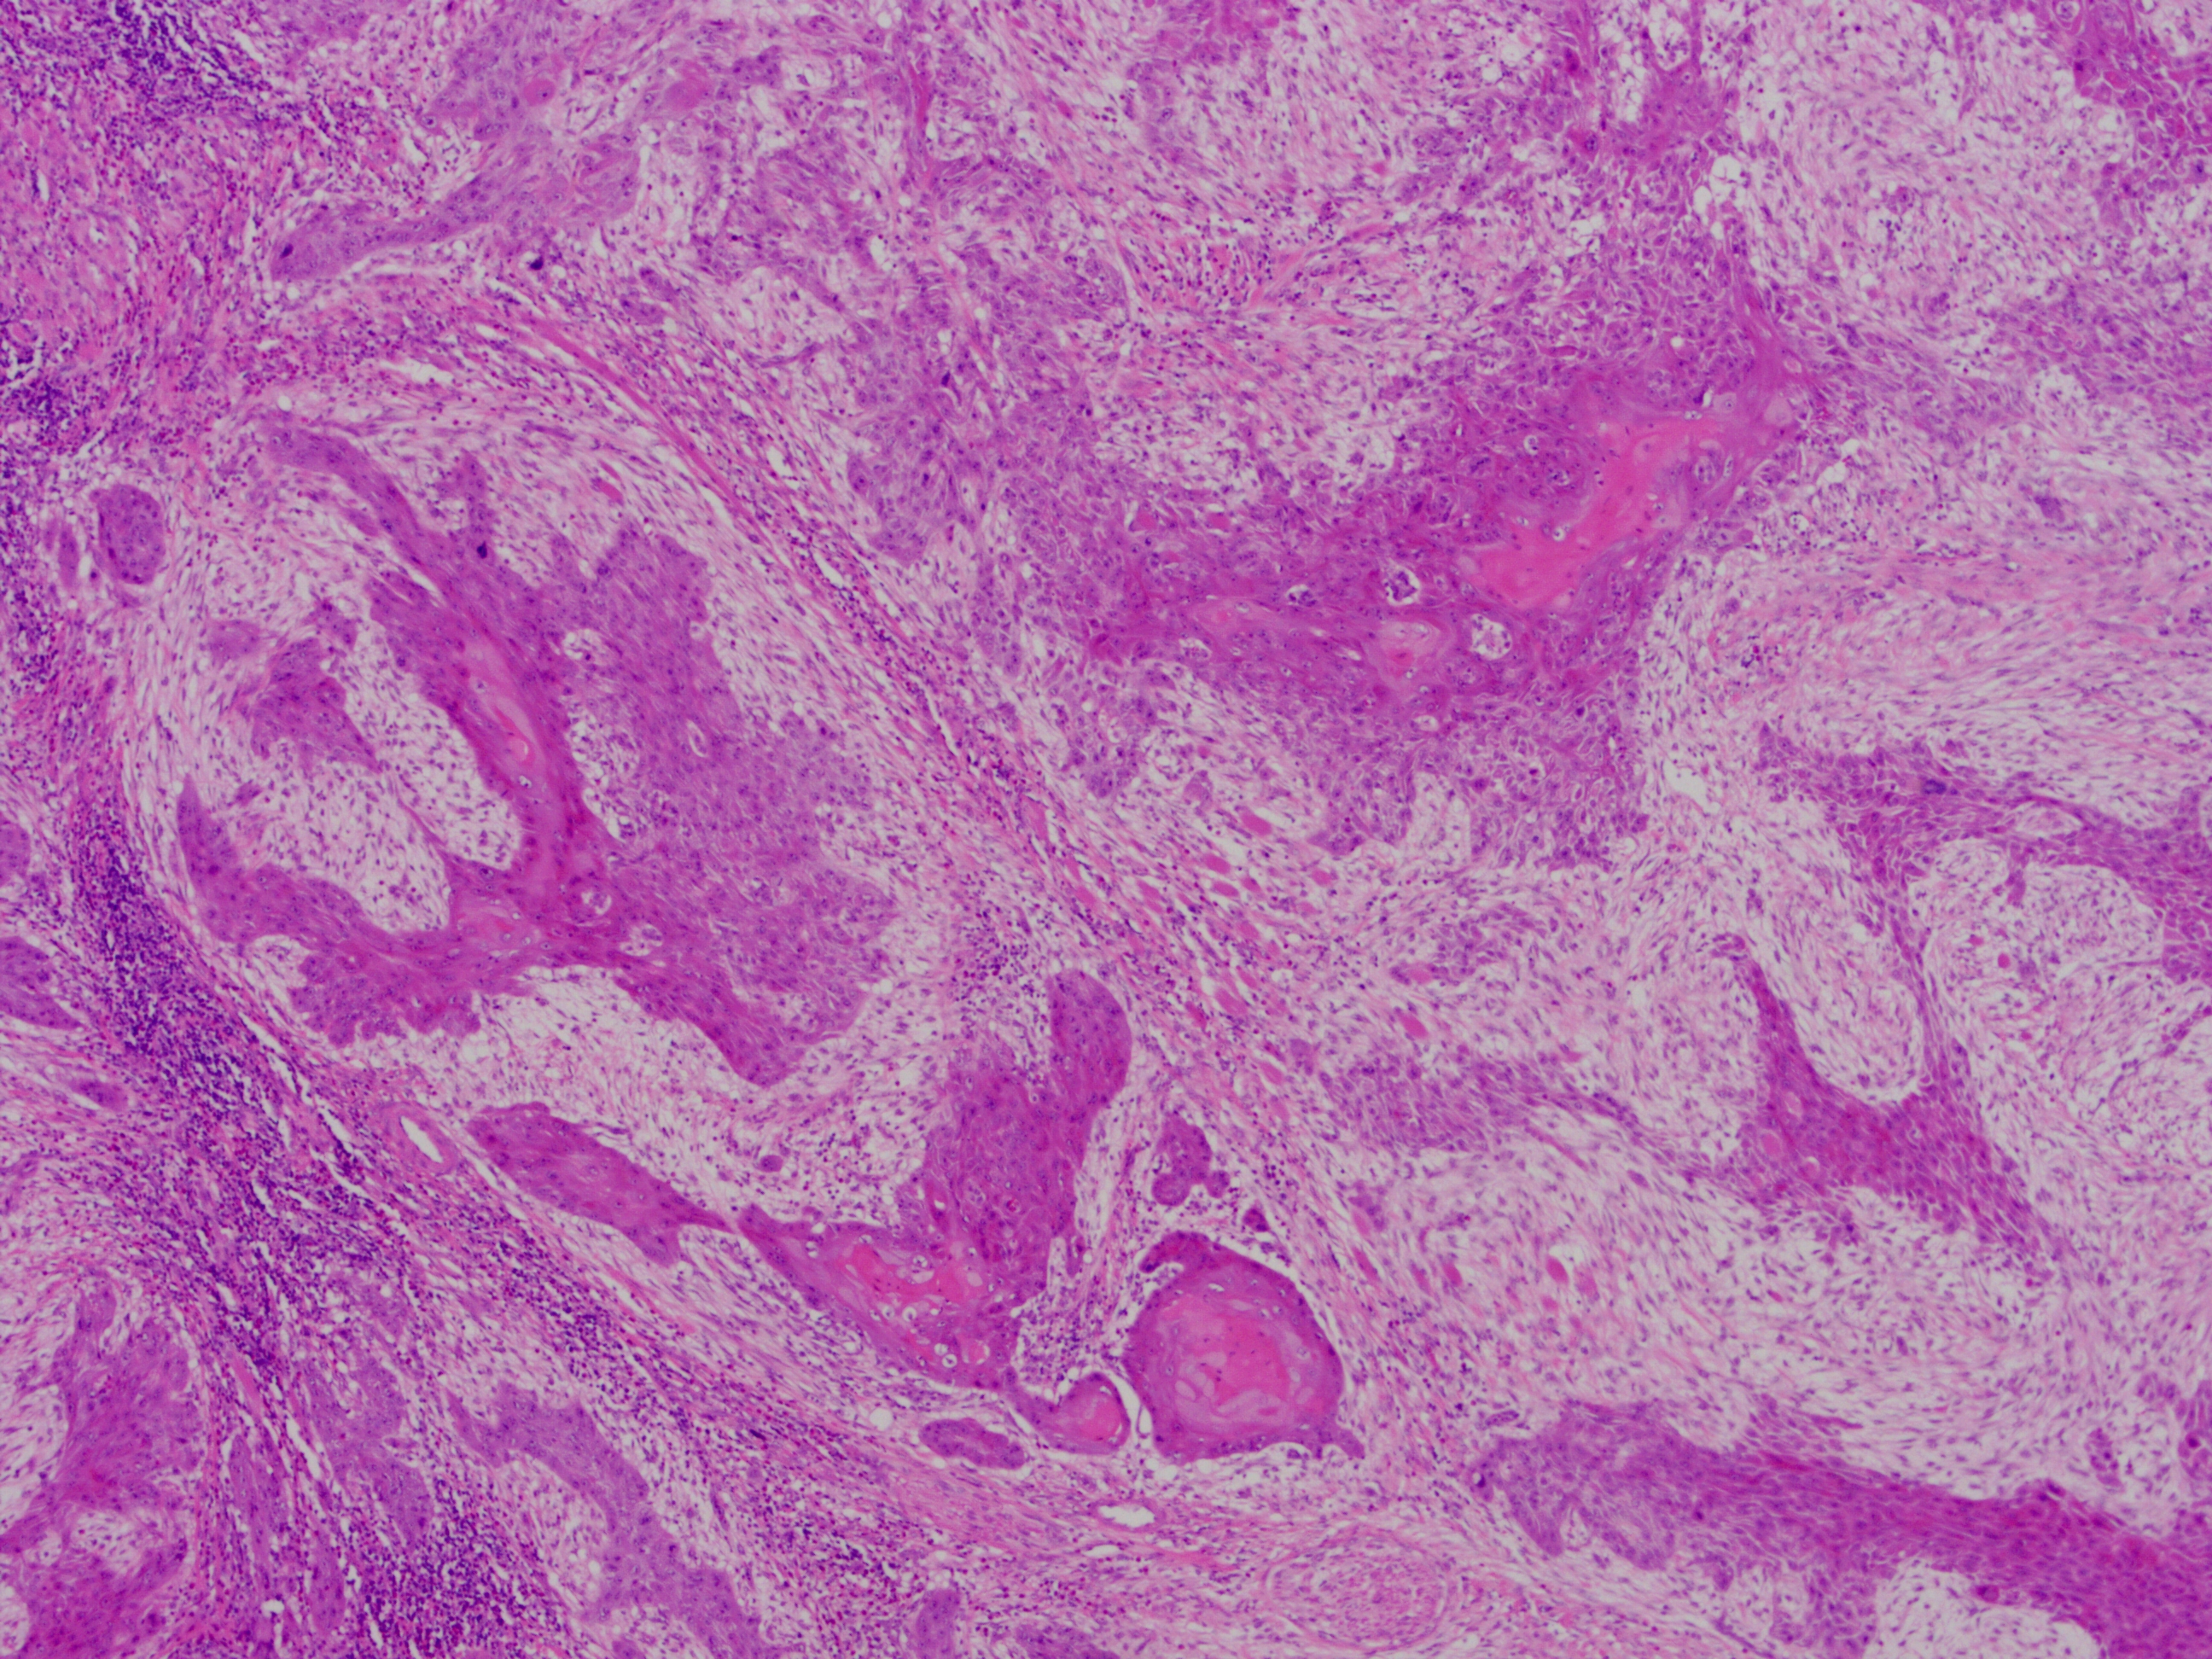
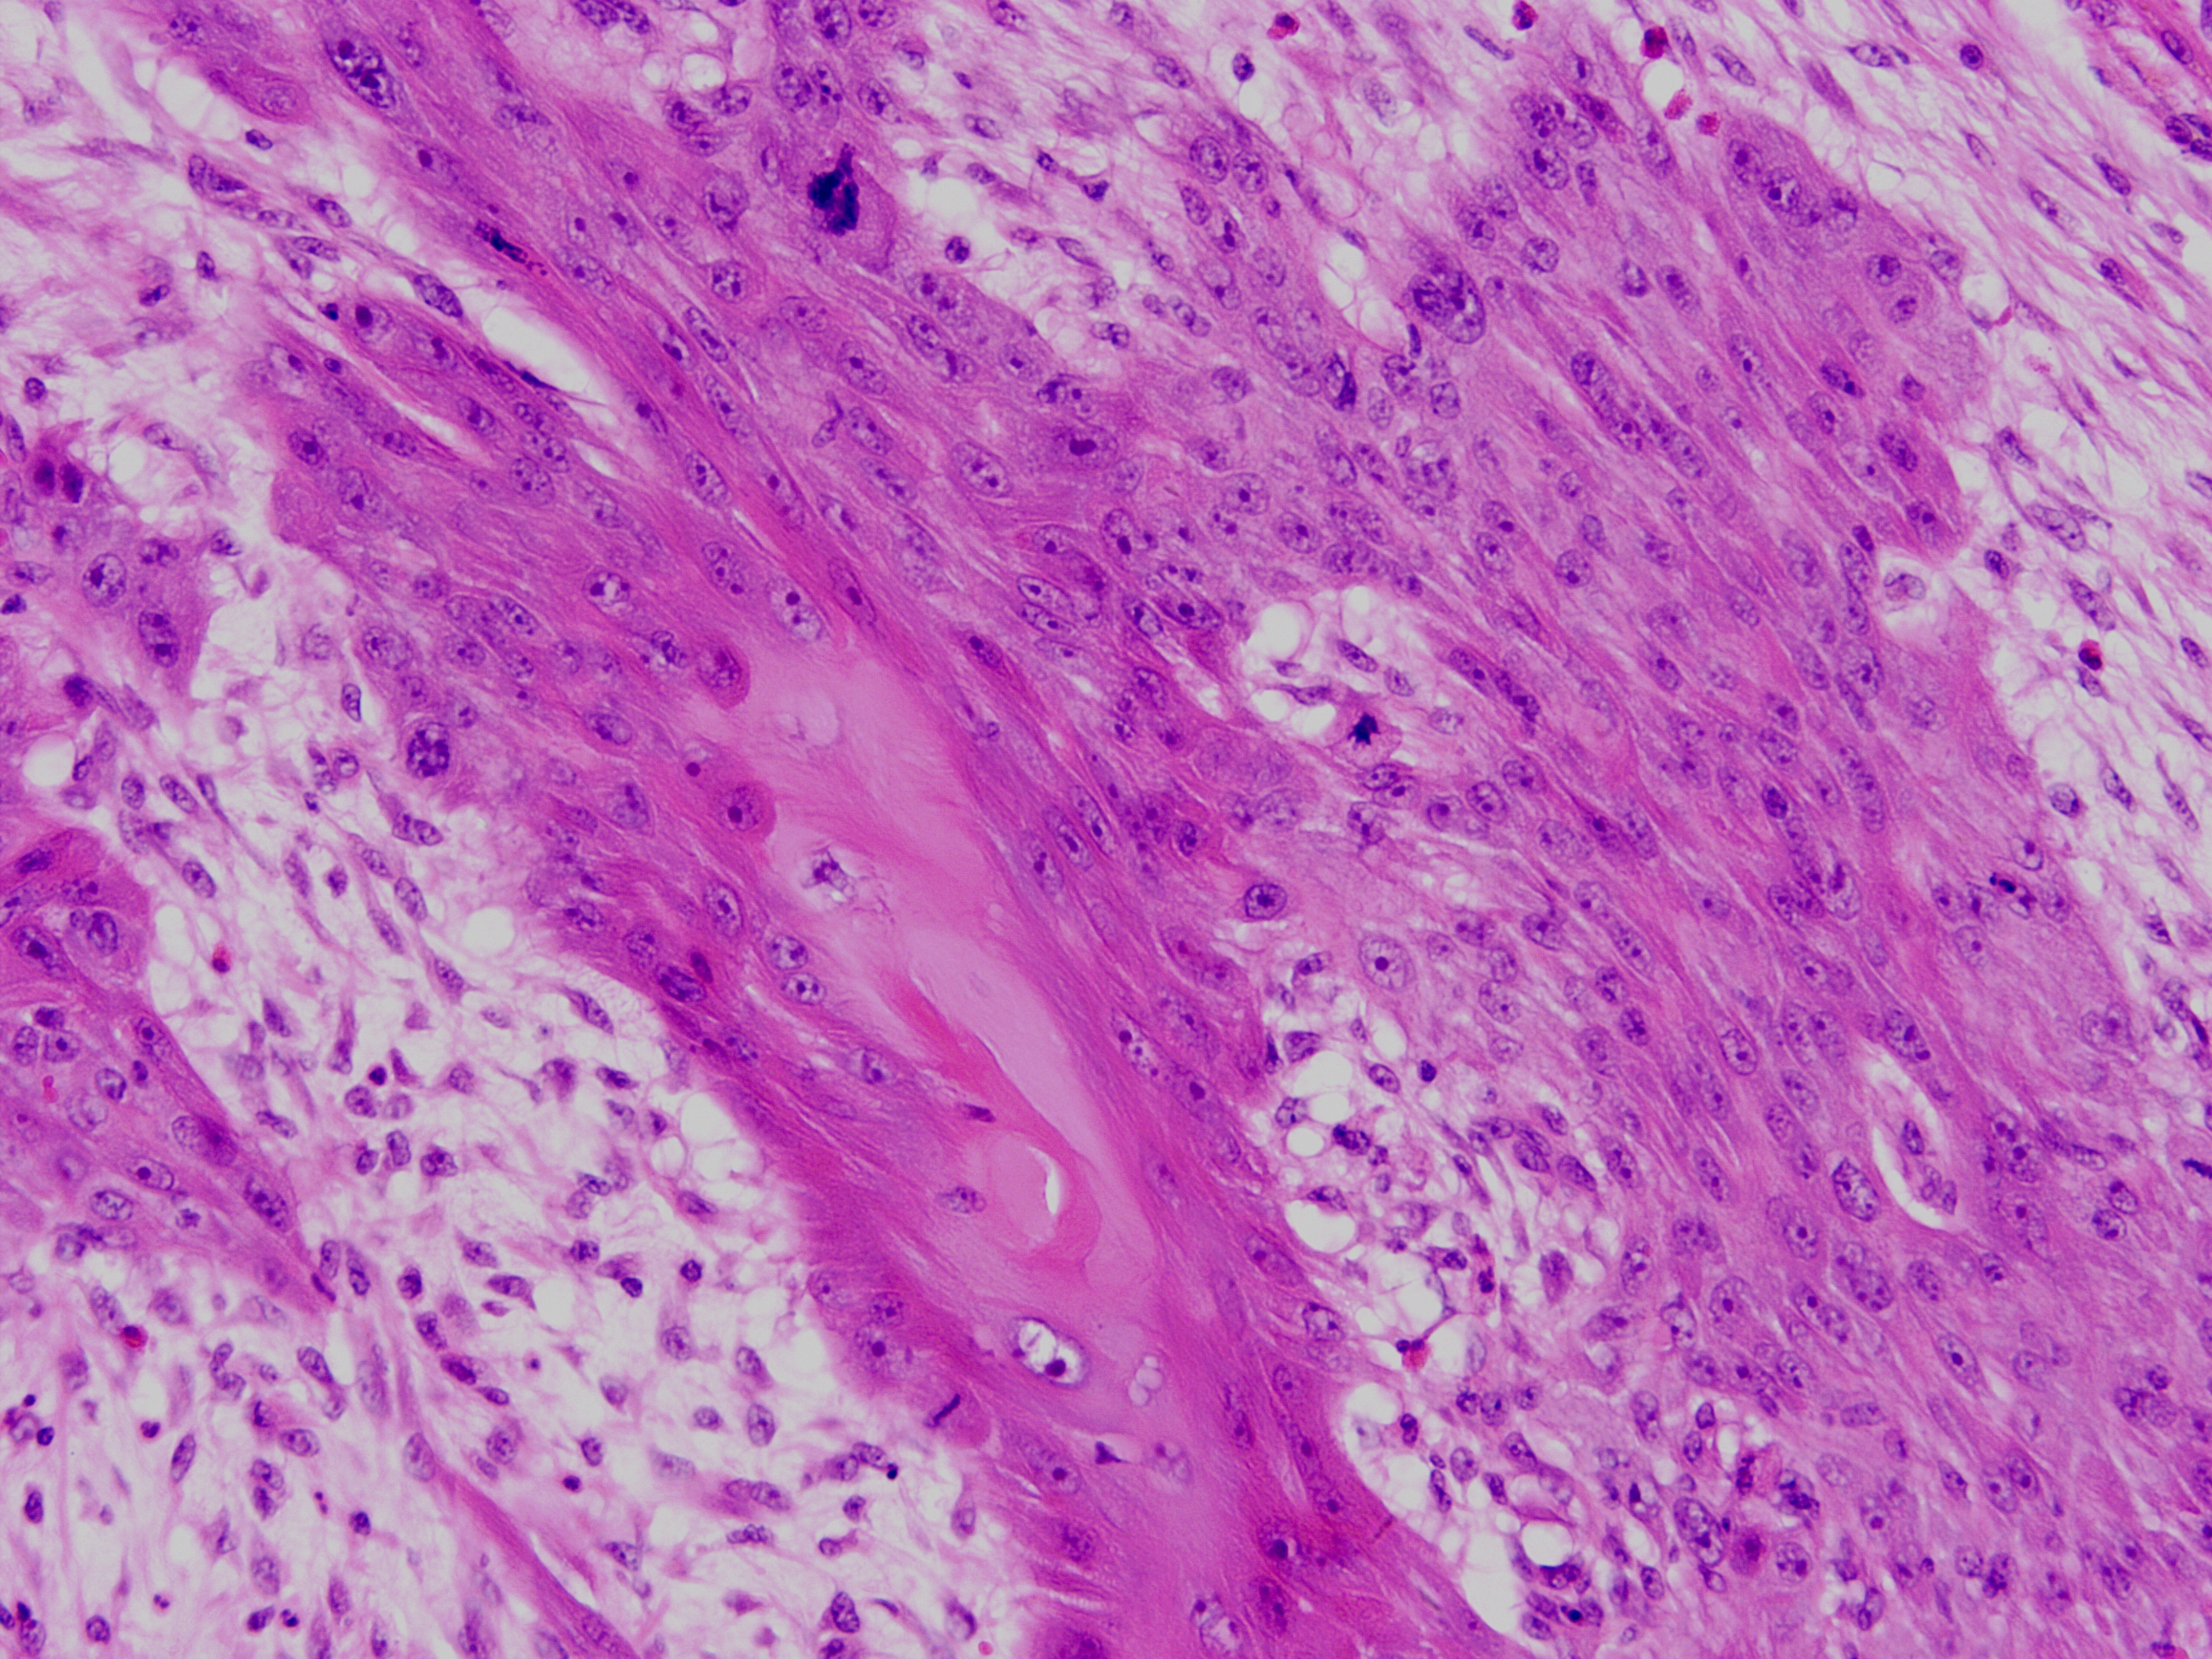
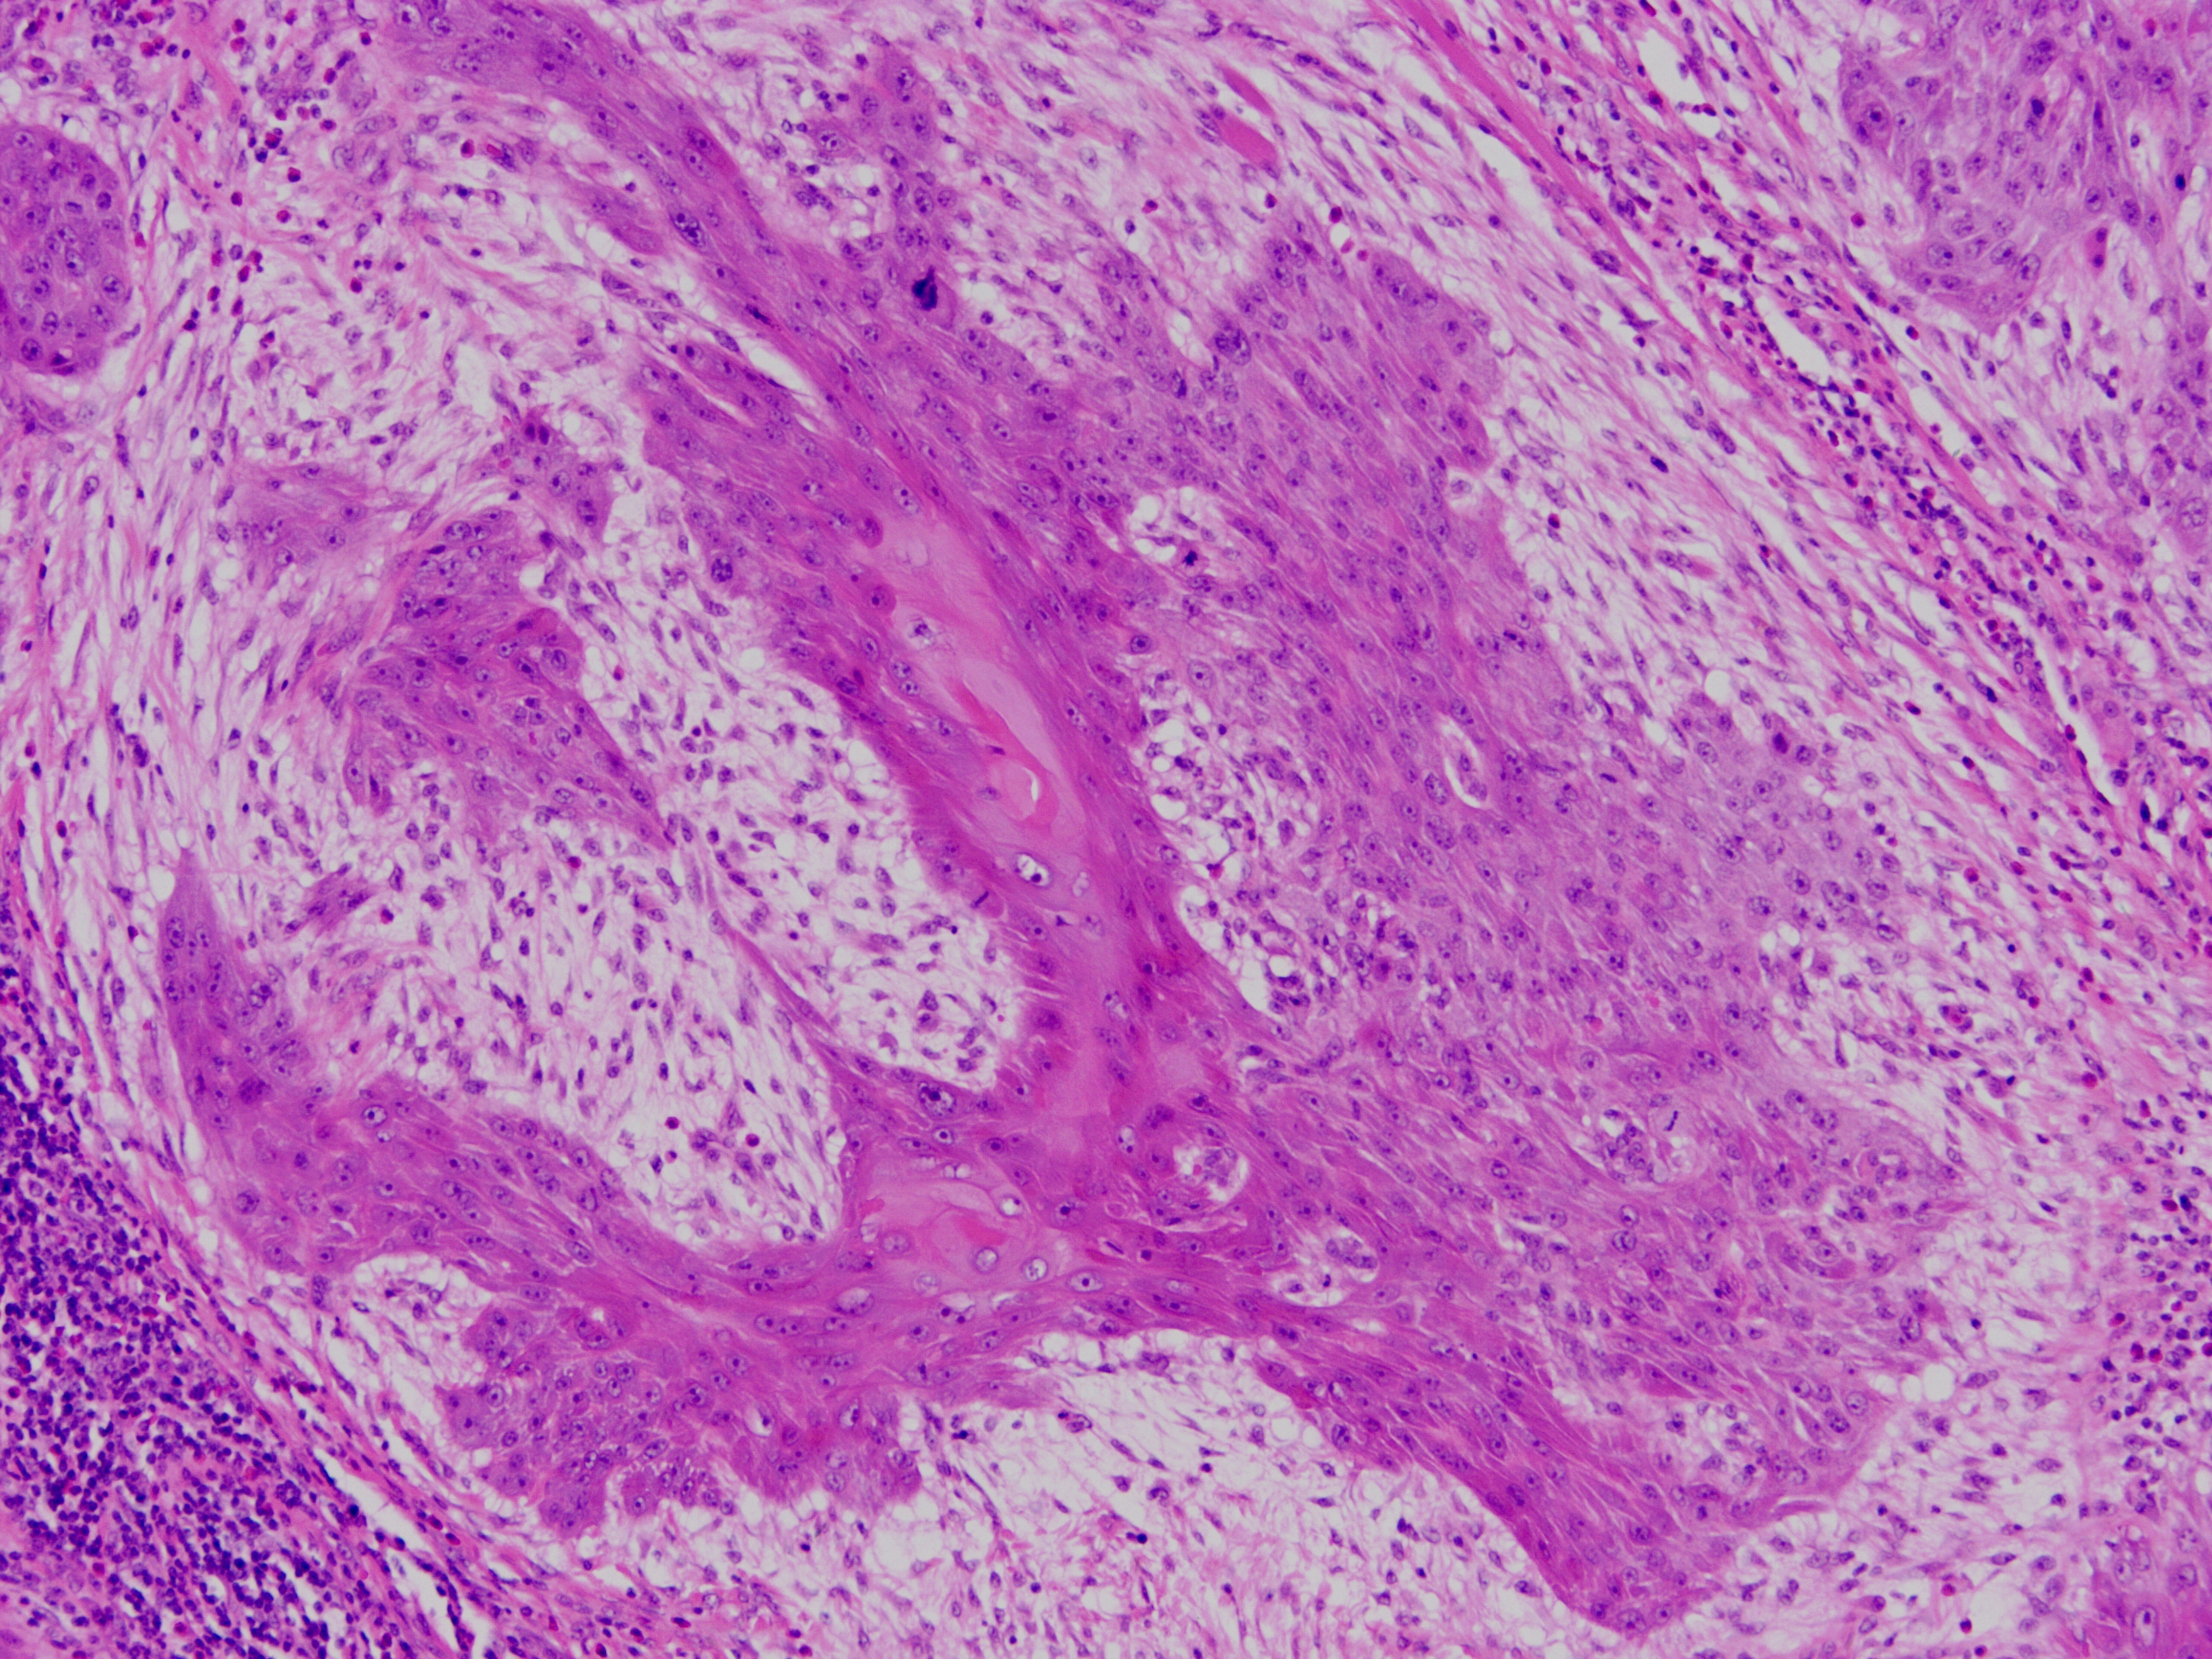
Three views of one area at total magnifications of 40×, 200× and 100×, in that order: a lesion removed from the tongue, stained with H&E, showing the core of the tumor.
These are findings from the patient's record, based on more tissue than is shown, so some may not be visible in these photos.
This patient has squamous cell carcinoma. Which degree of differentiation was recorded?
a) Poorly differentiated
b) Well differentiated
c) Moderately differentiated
Answer: c) Moderately differentiated.
There is no record of vascular invasion, perineural invasion or lymph node metastasis. The record gives the resection margin as clear of tumor.